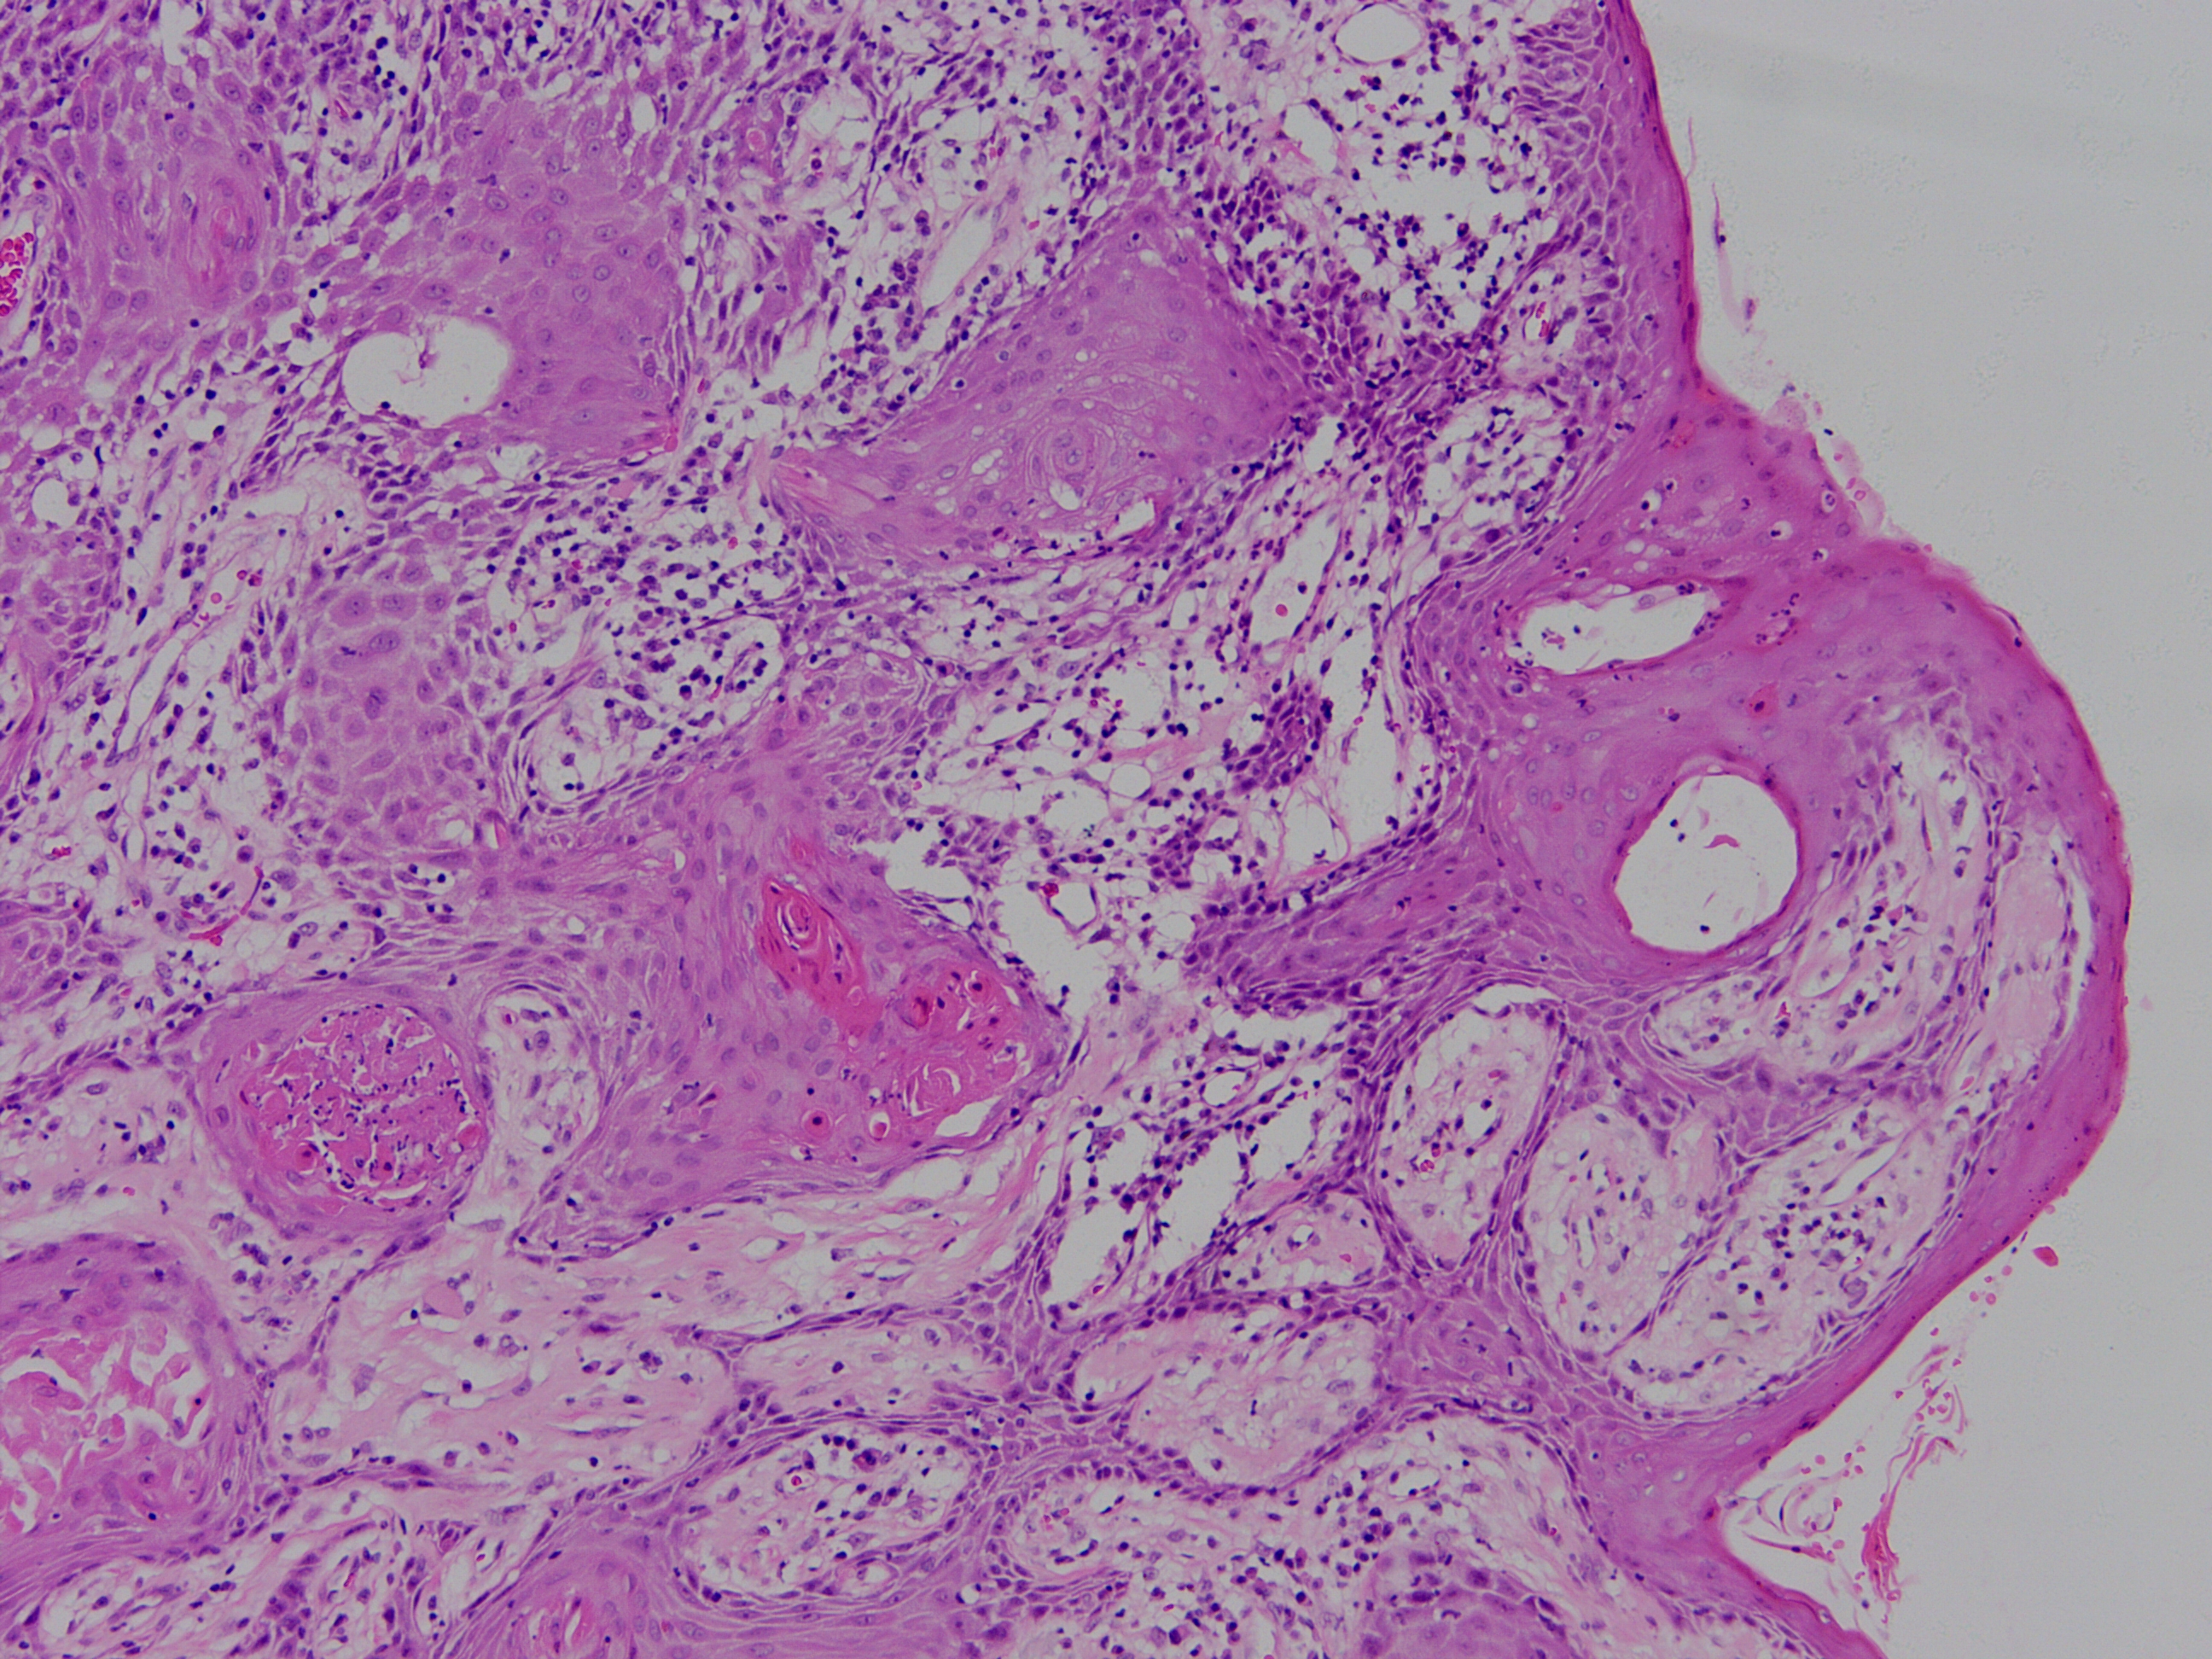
View 1: total magnification 100×.
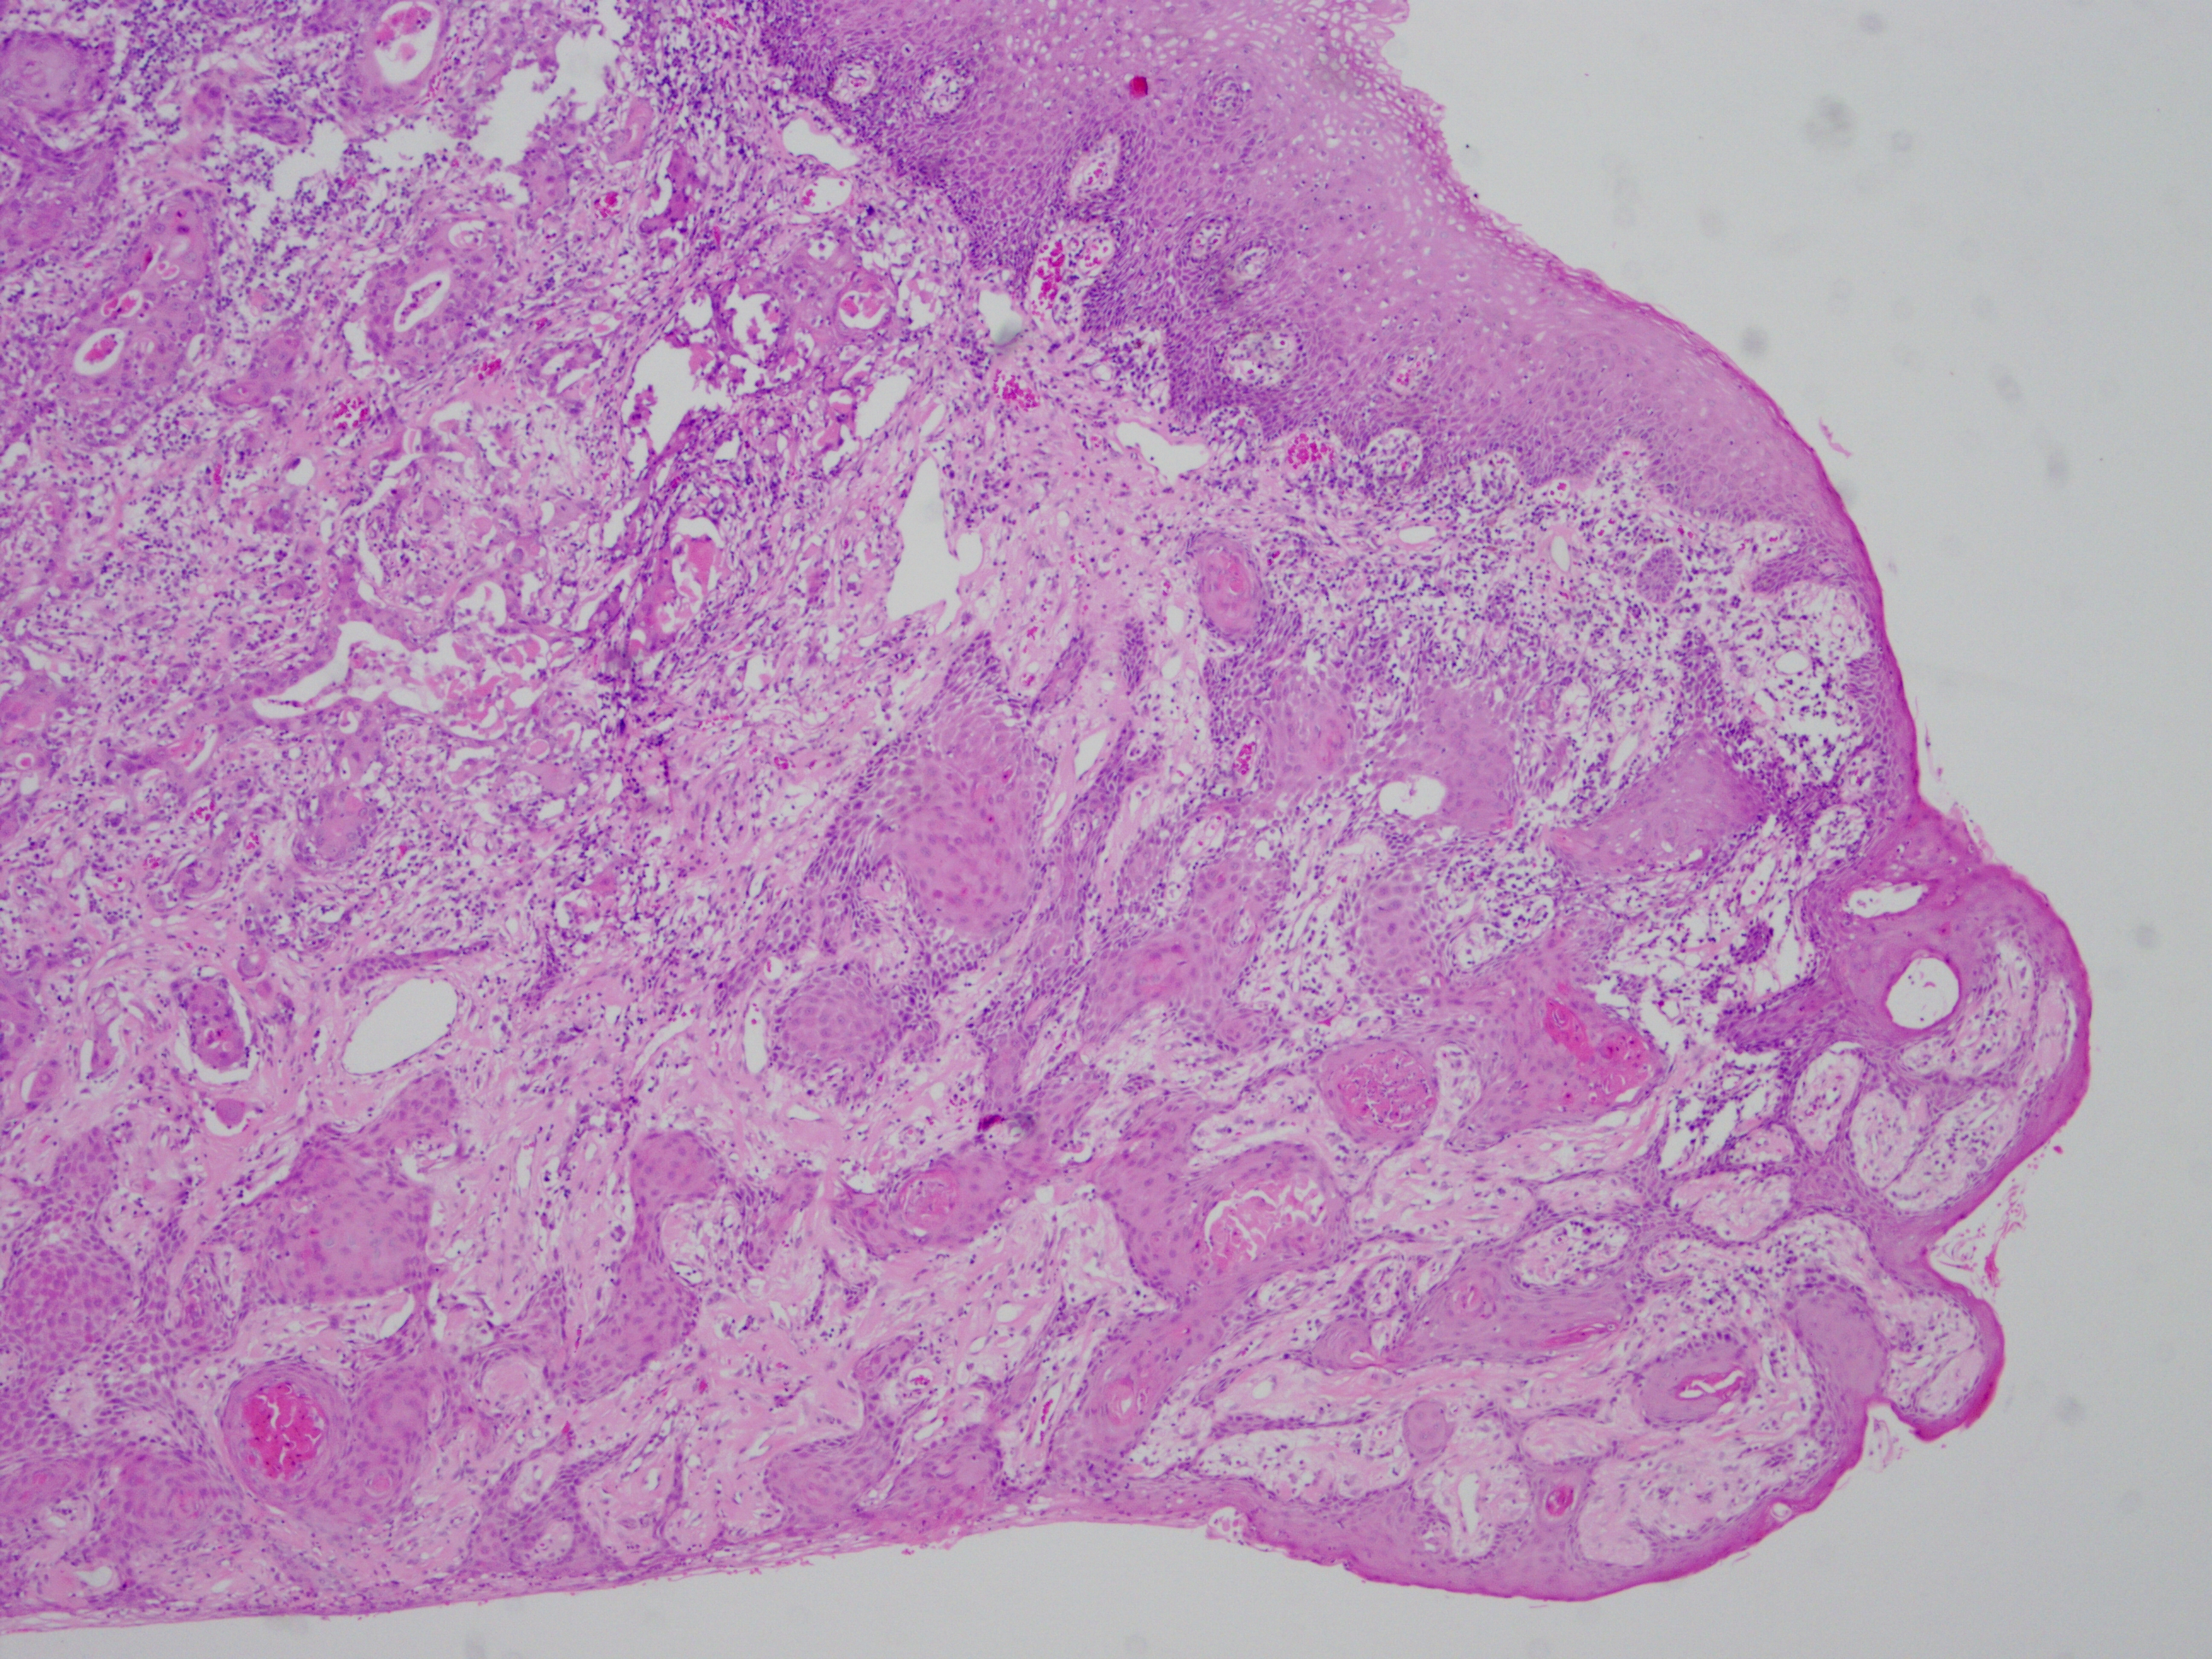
View 2: total magnification 40×.
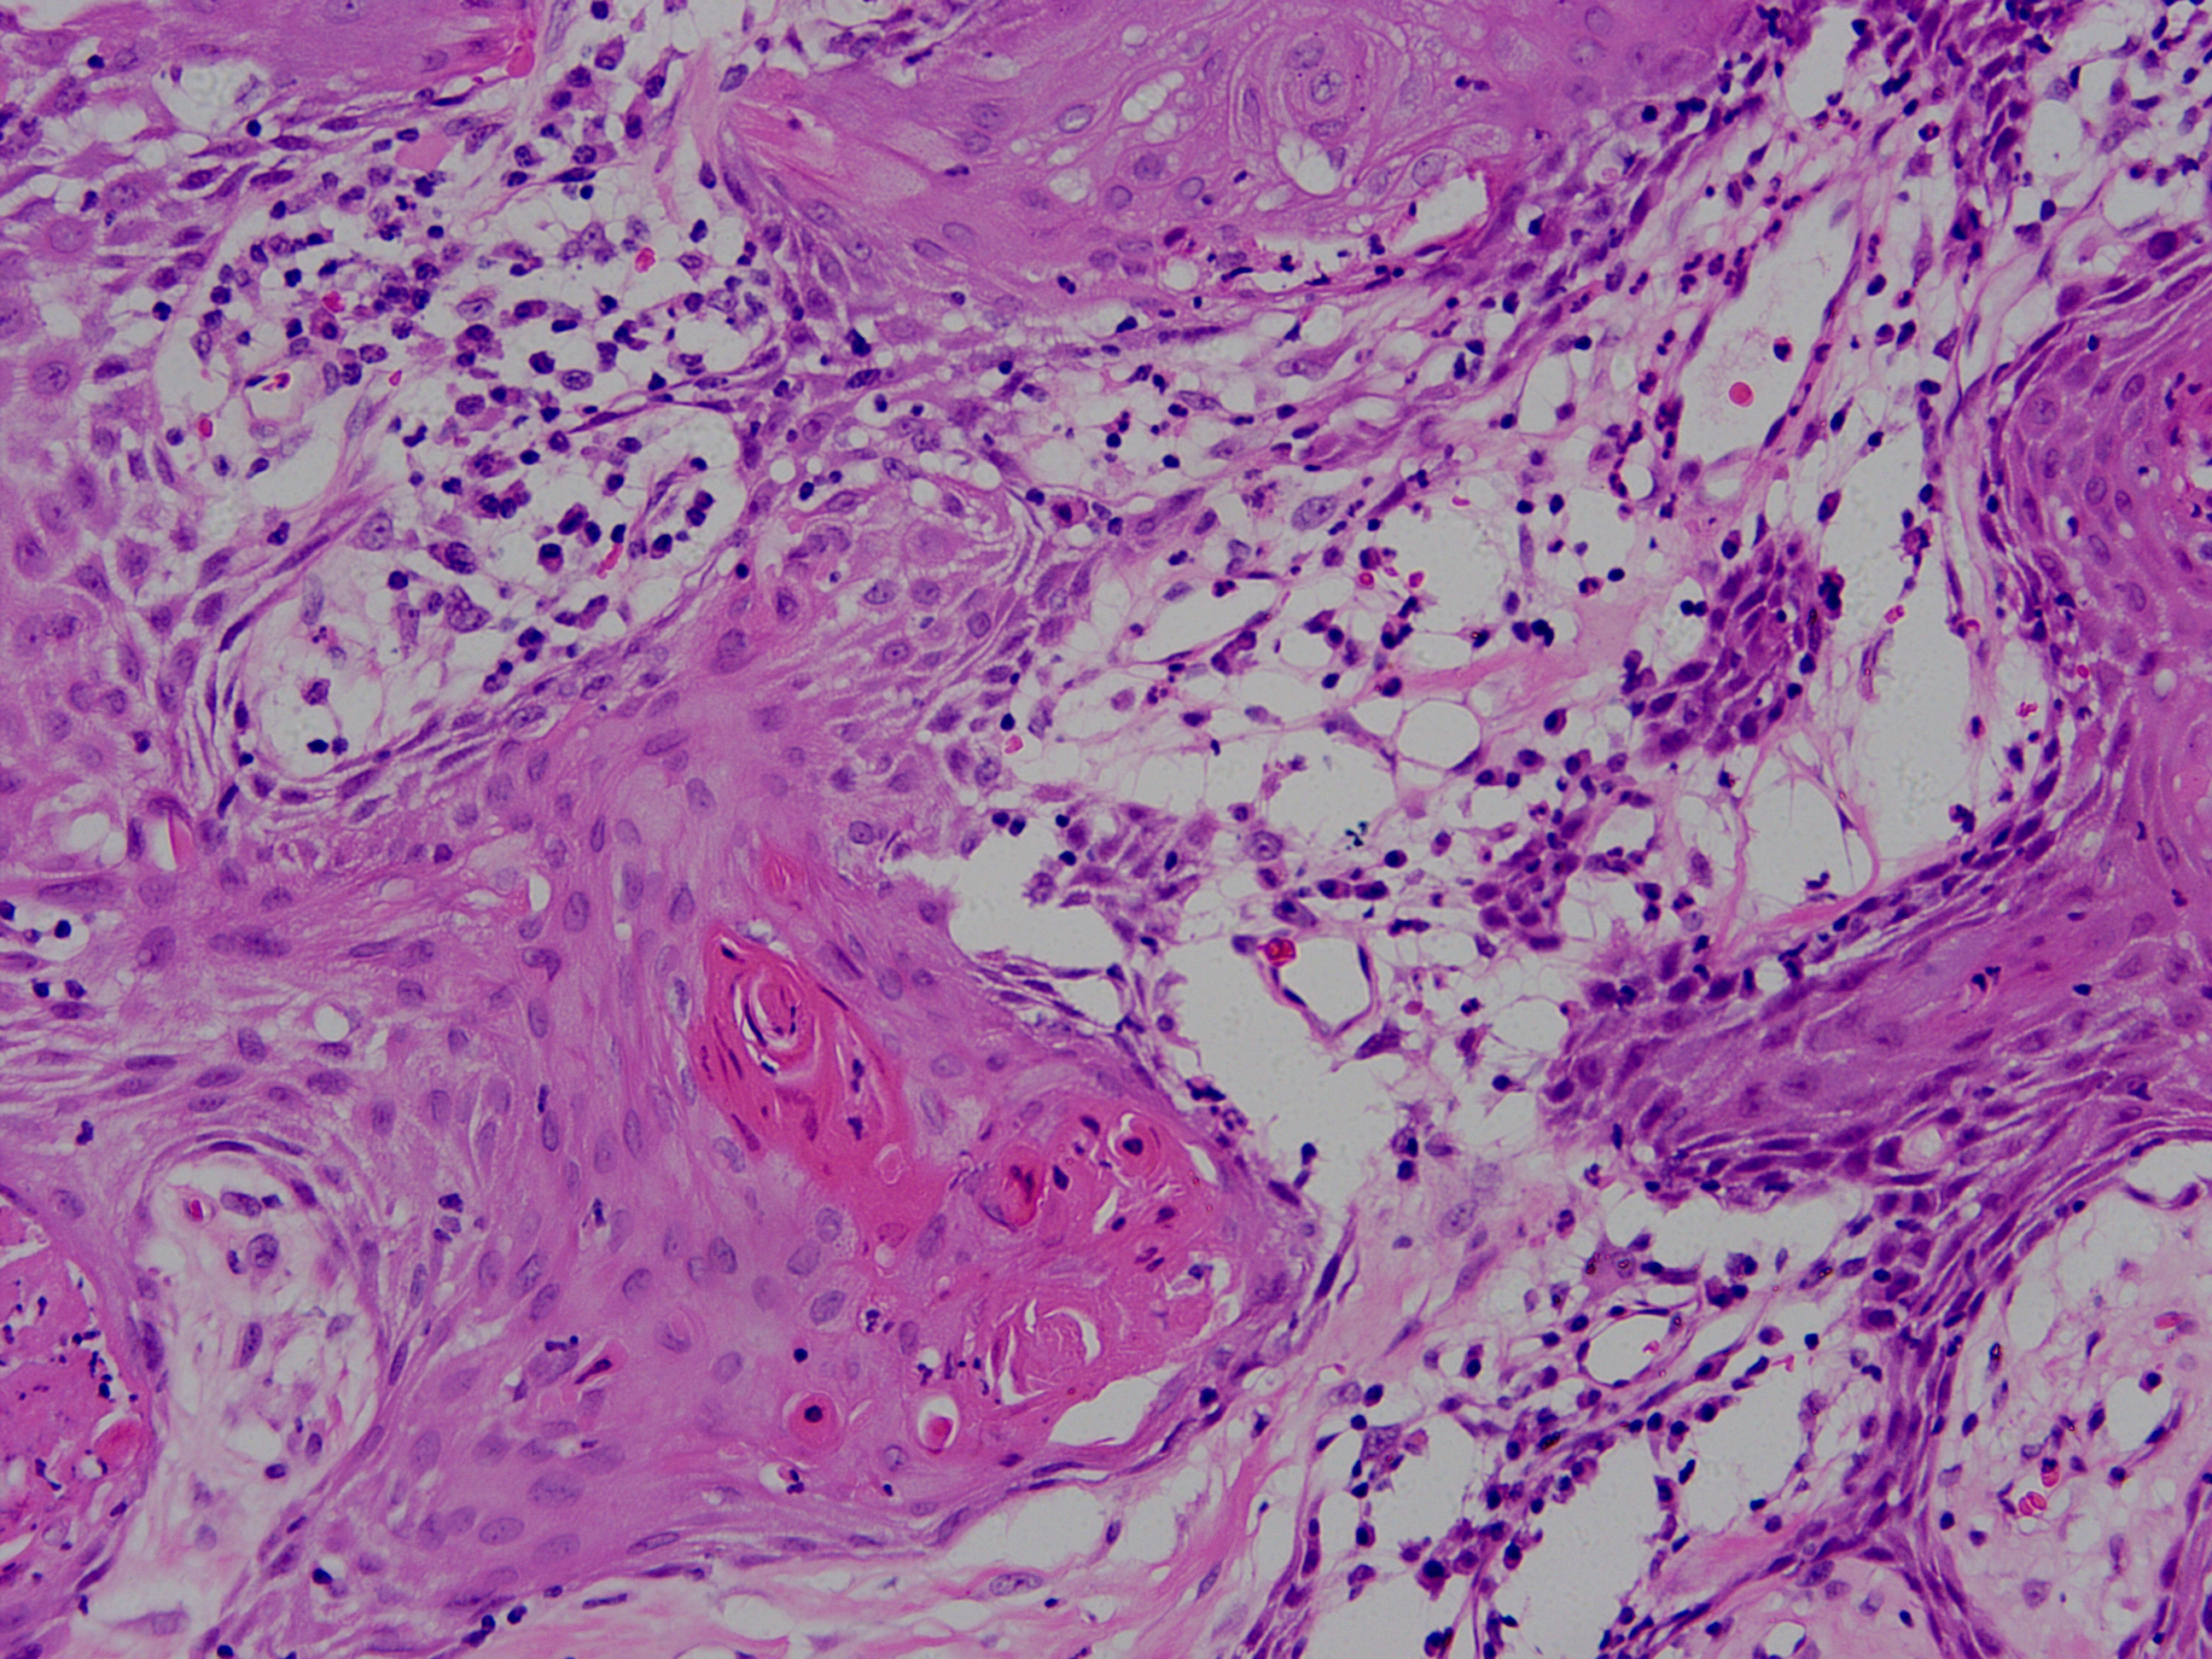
View 3: total magnification 200×.
Paraffin section from the inner cheek, H&E: three views of one area from the tumor.
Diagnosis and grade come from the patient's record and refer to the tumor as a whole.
The recorded diagnosis is moderately differentiated oral squamous cell carcinoma.